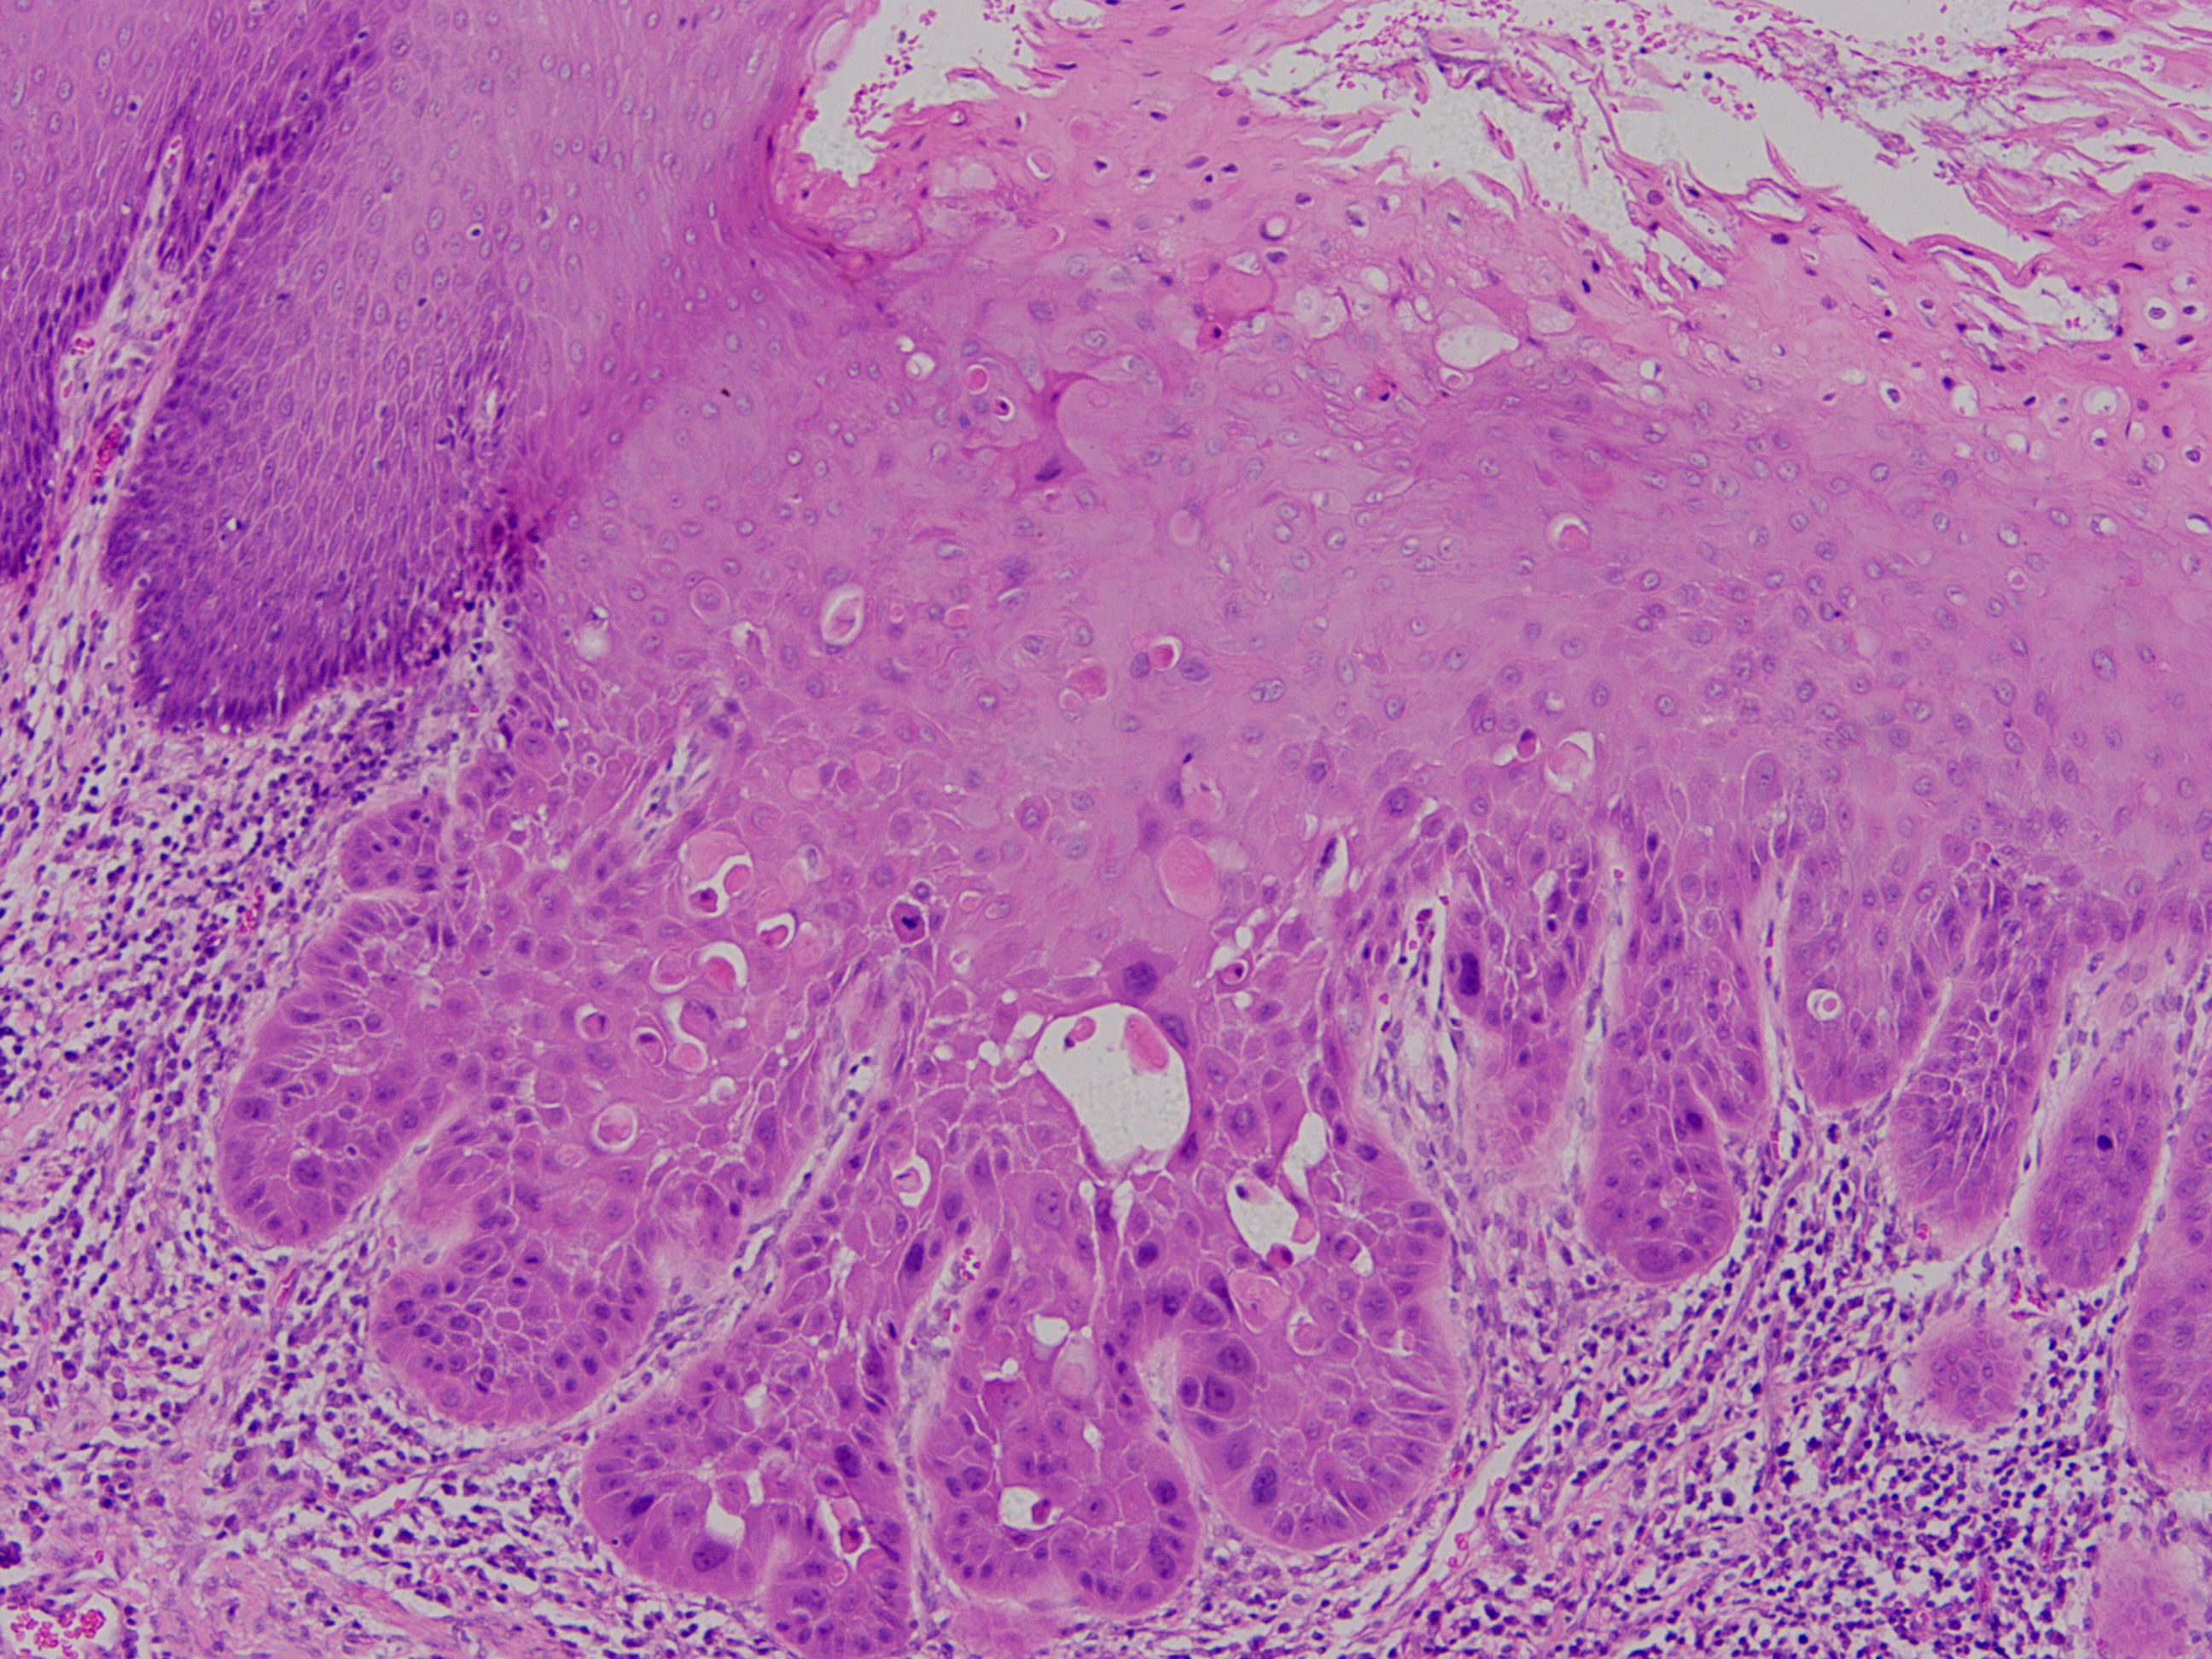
Figure 1. H&E, original magnification x100.
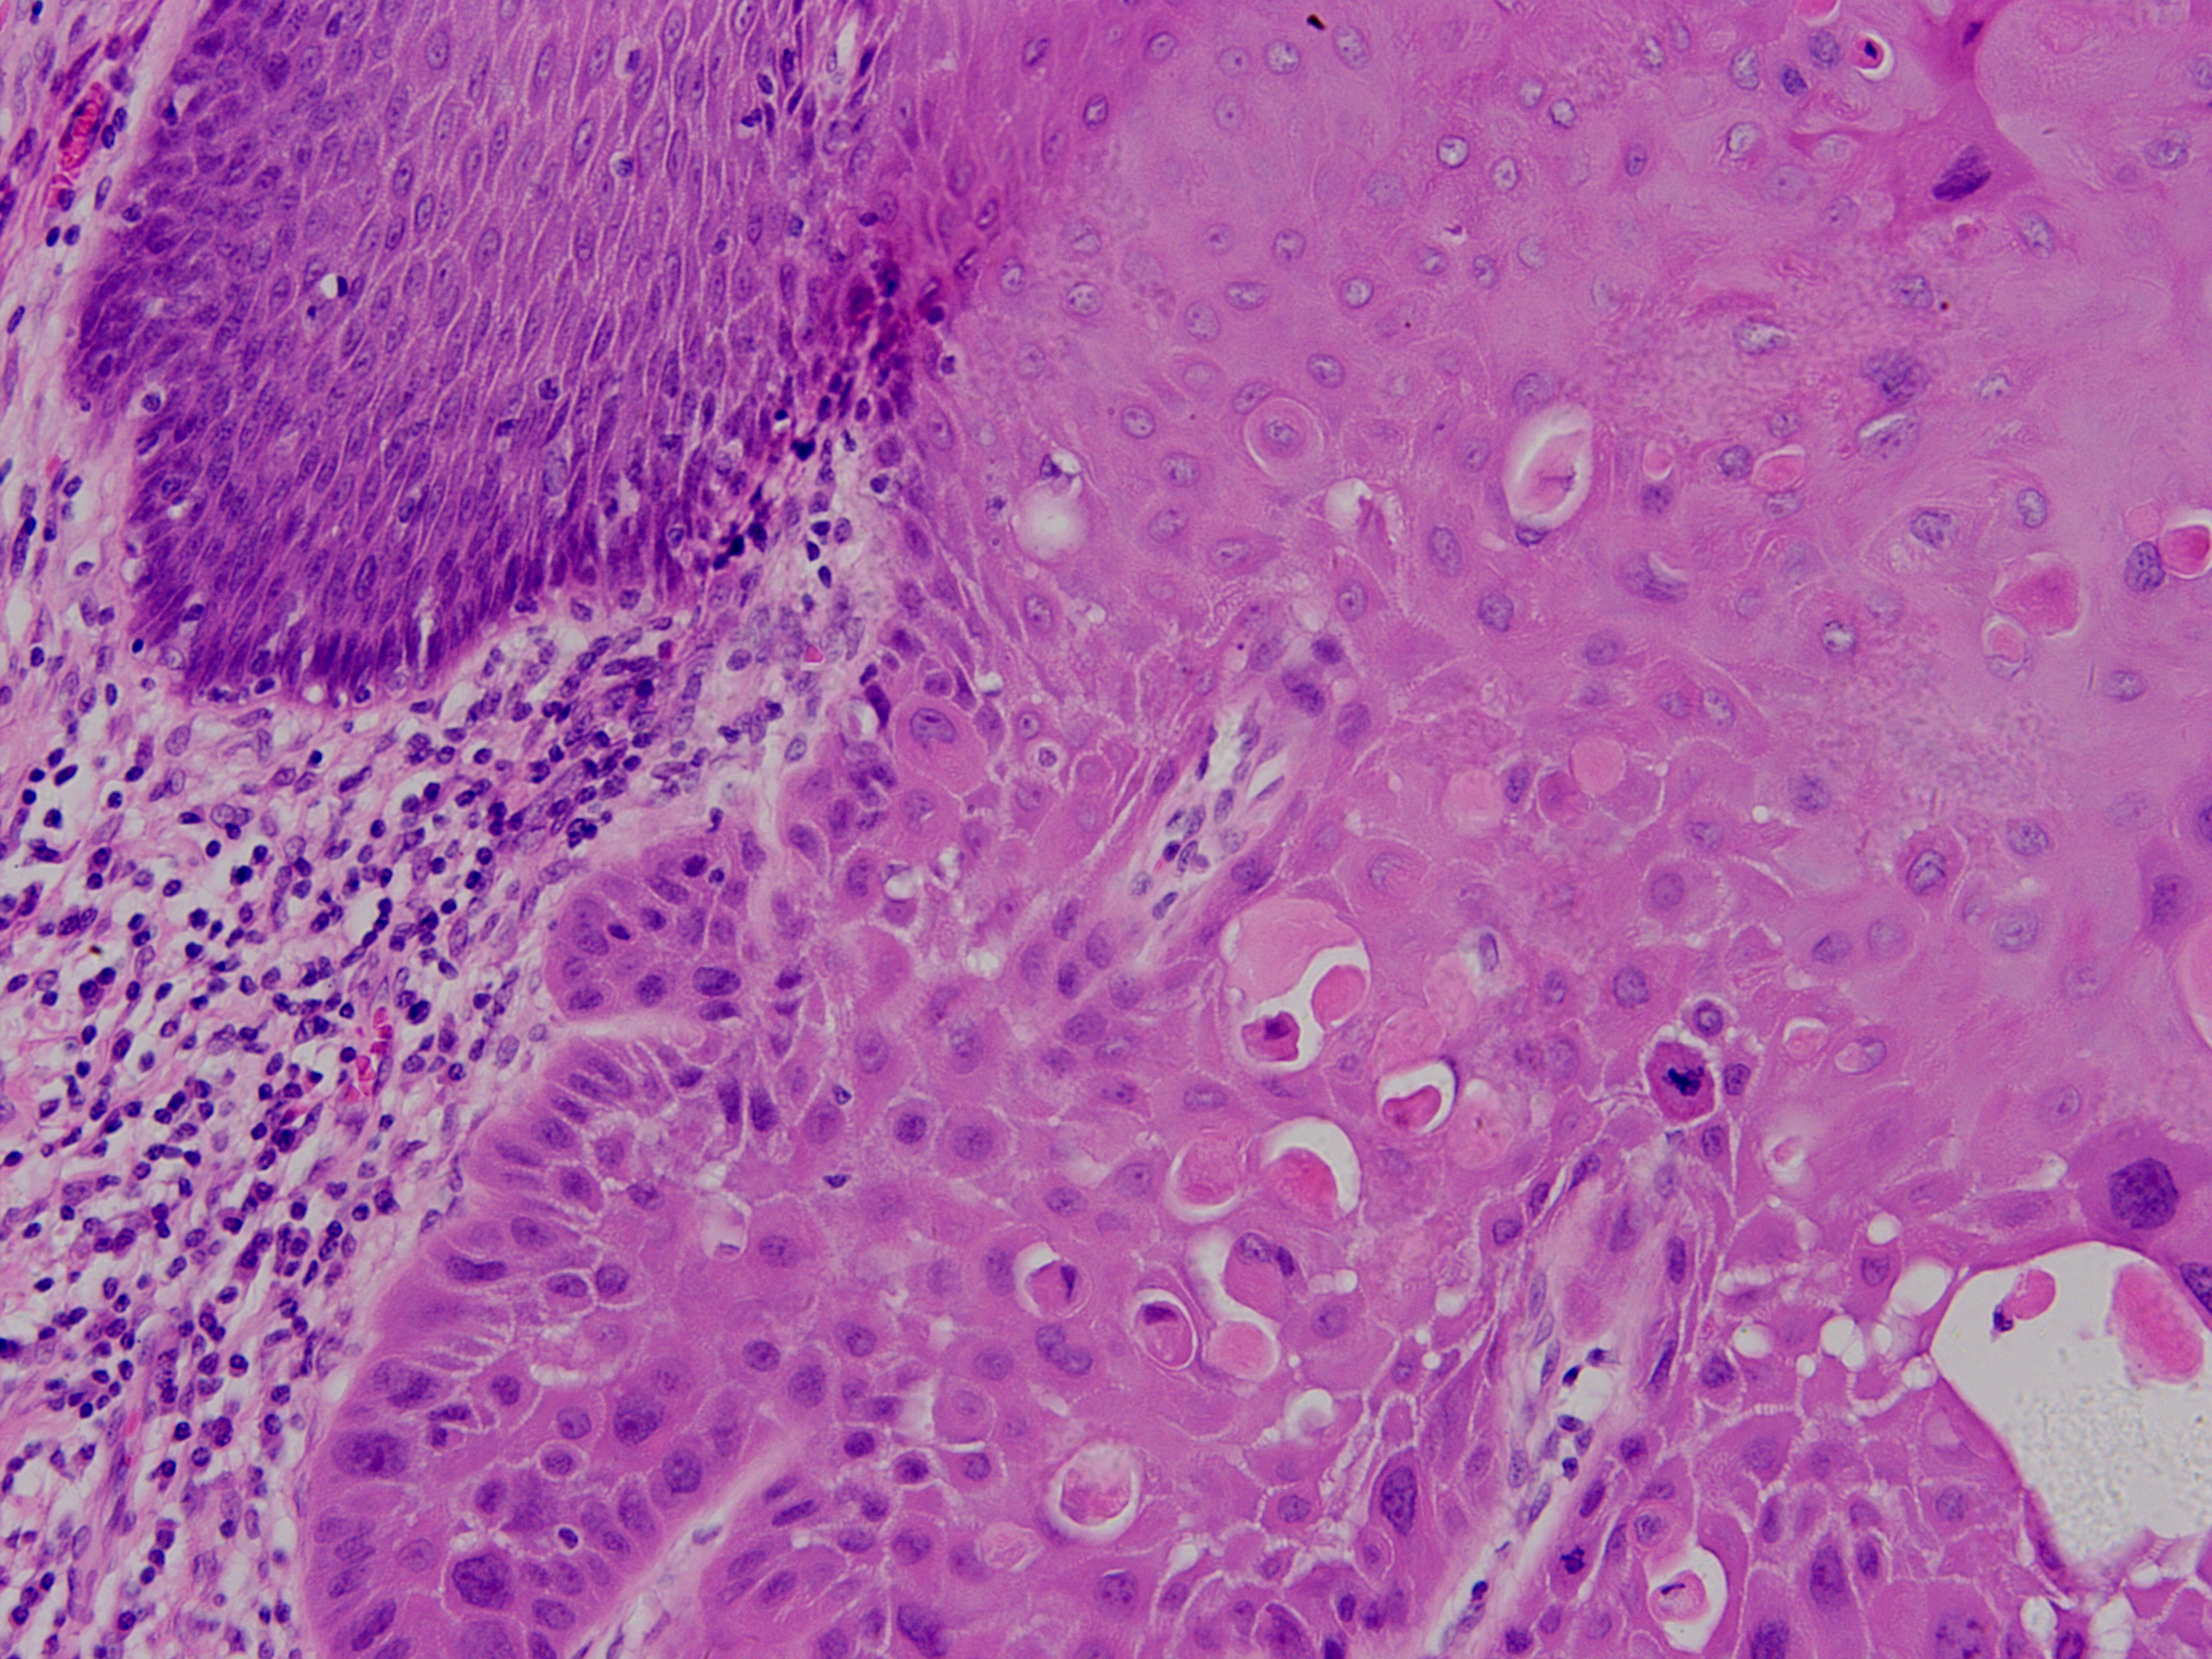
Figure 2. H&E, original magnification x200.
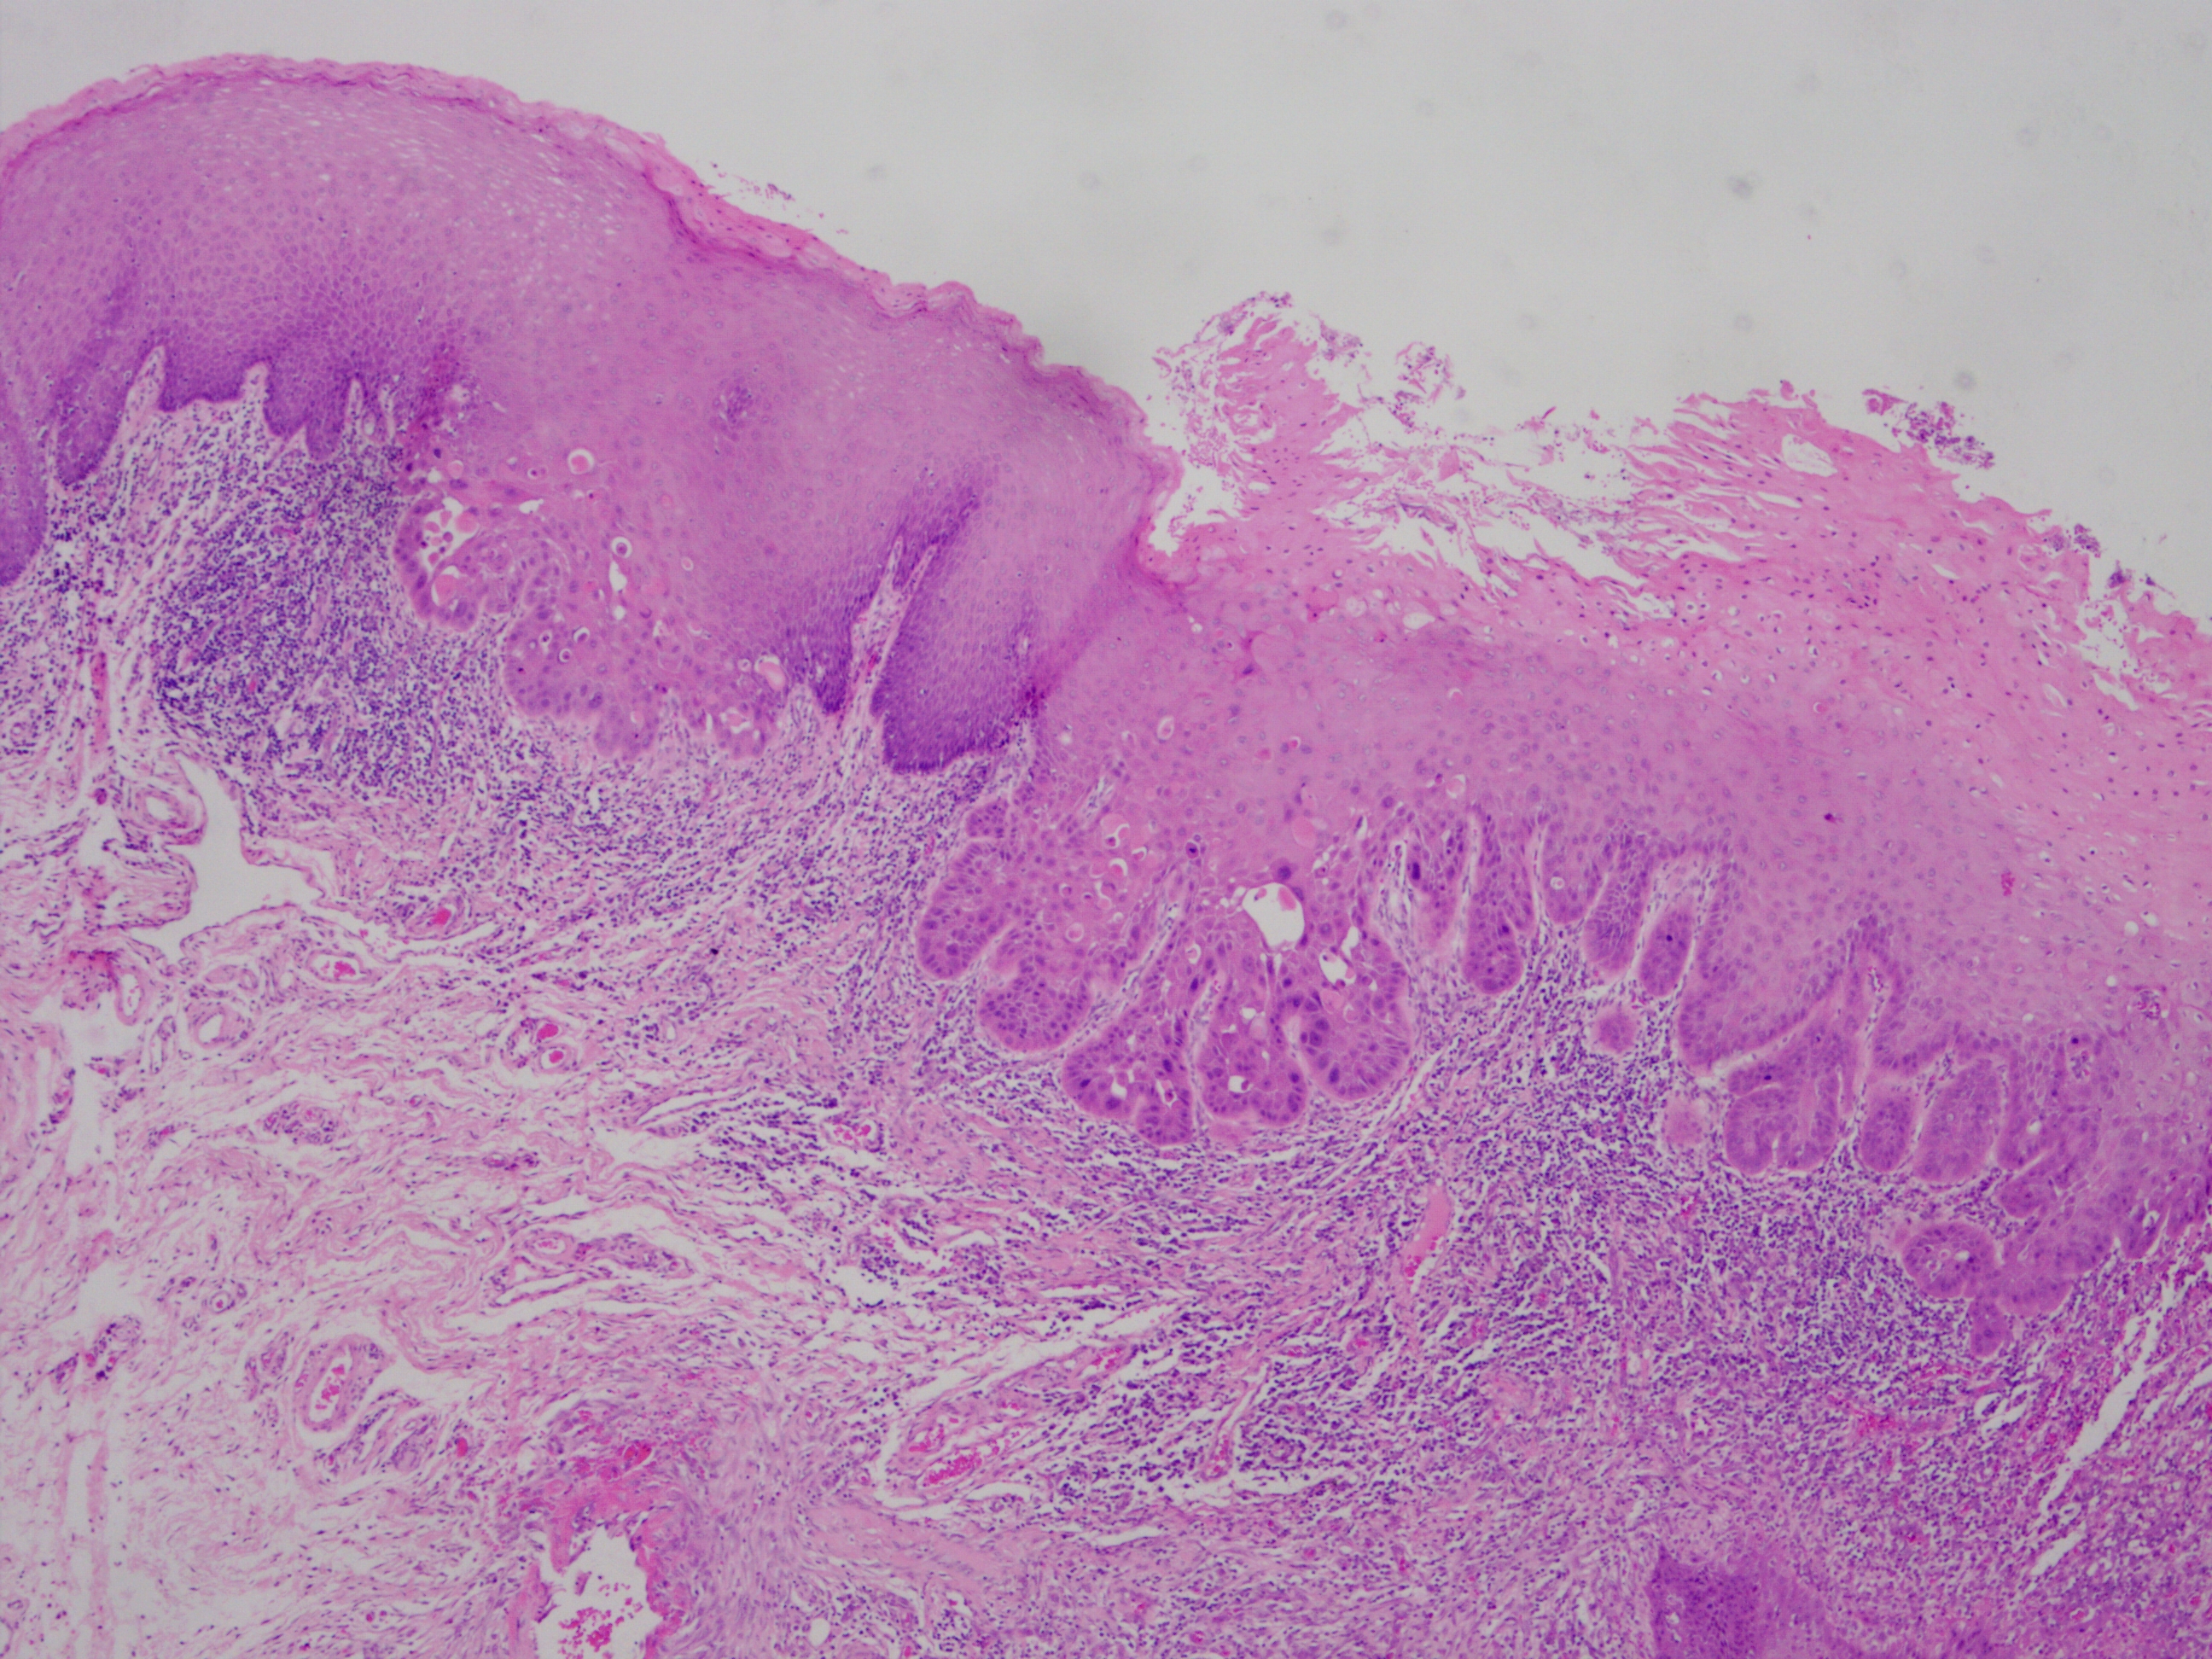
Figure 3. H&E, original magnification x40.
H&E section from the tongue showing the tumor.
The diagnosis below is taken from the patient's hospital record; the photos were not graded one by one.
The patient's tumor was reported as moderately differentiated squamous cell carcinoma of the tongue.